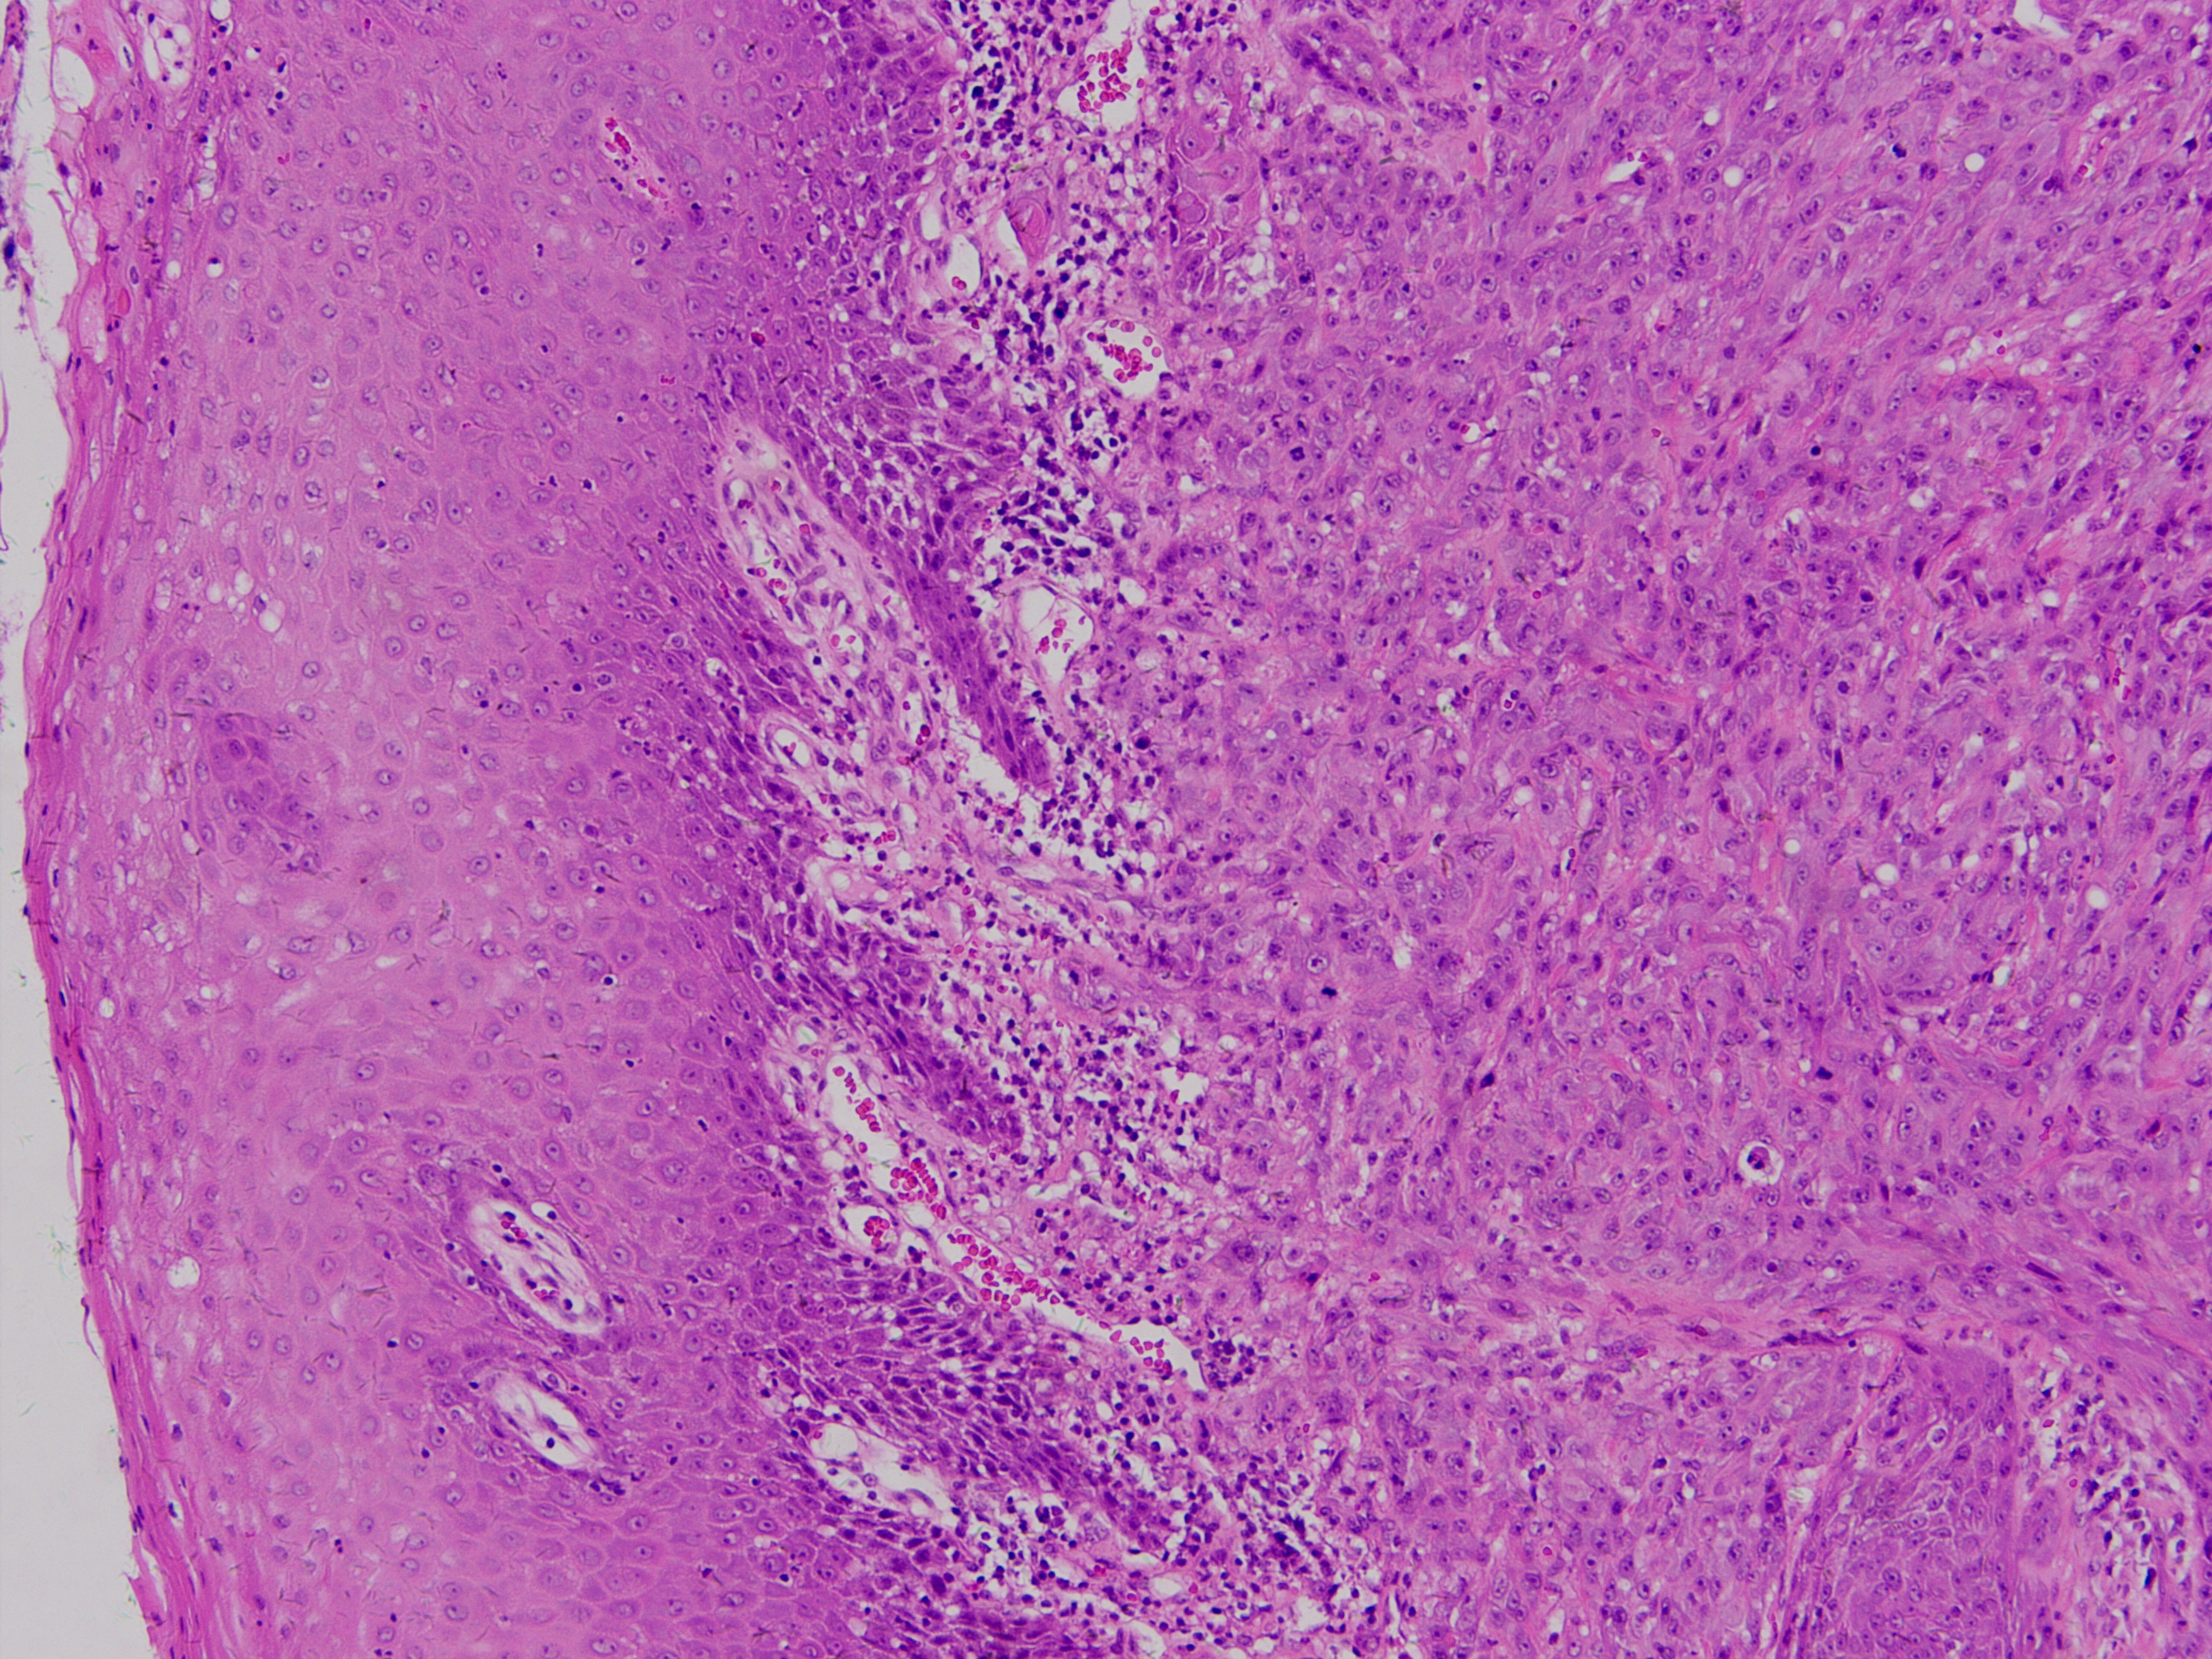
View 1: original magnification x100.
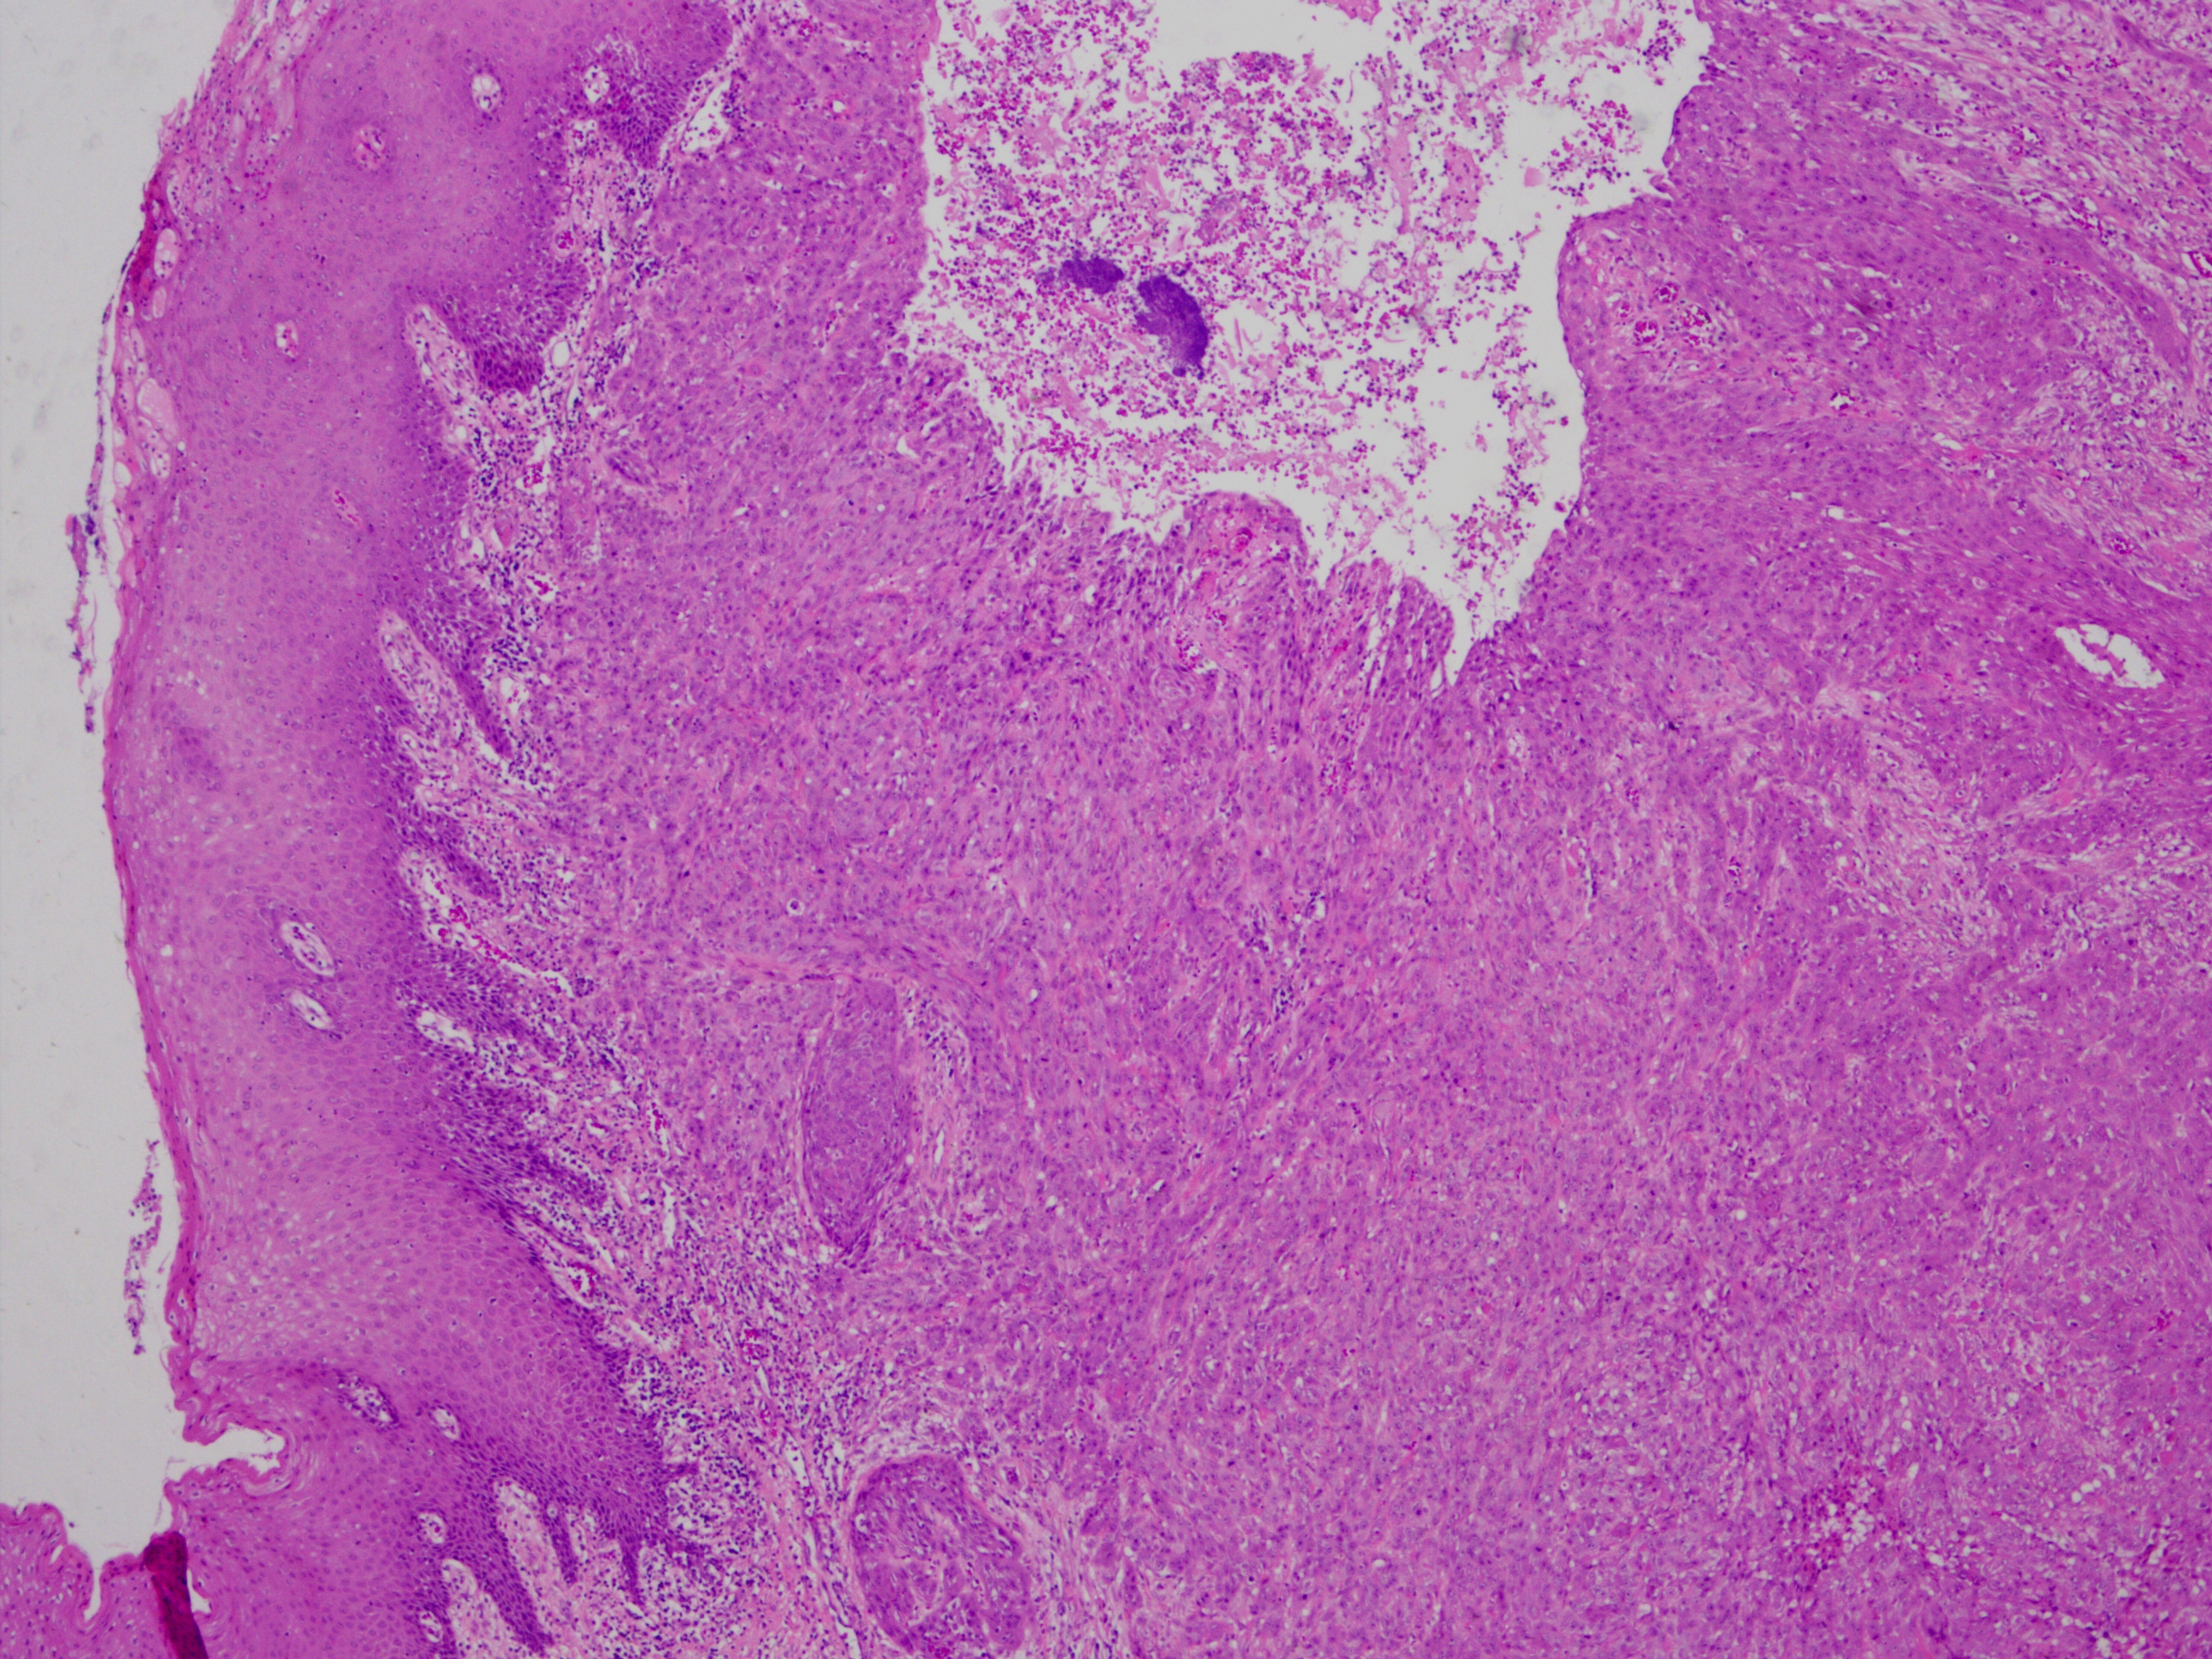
View 2: original magnification x40.
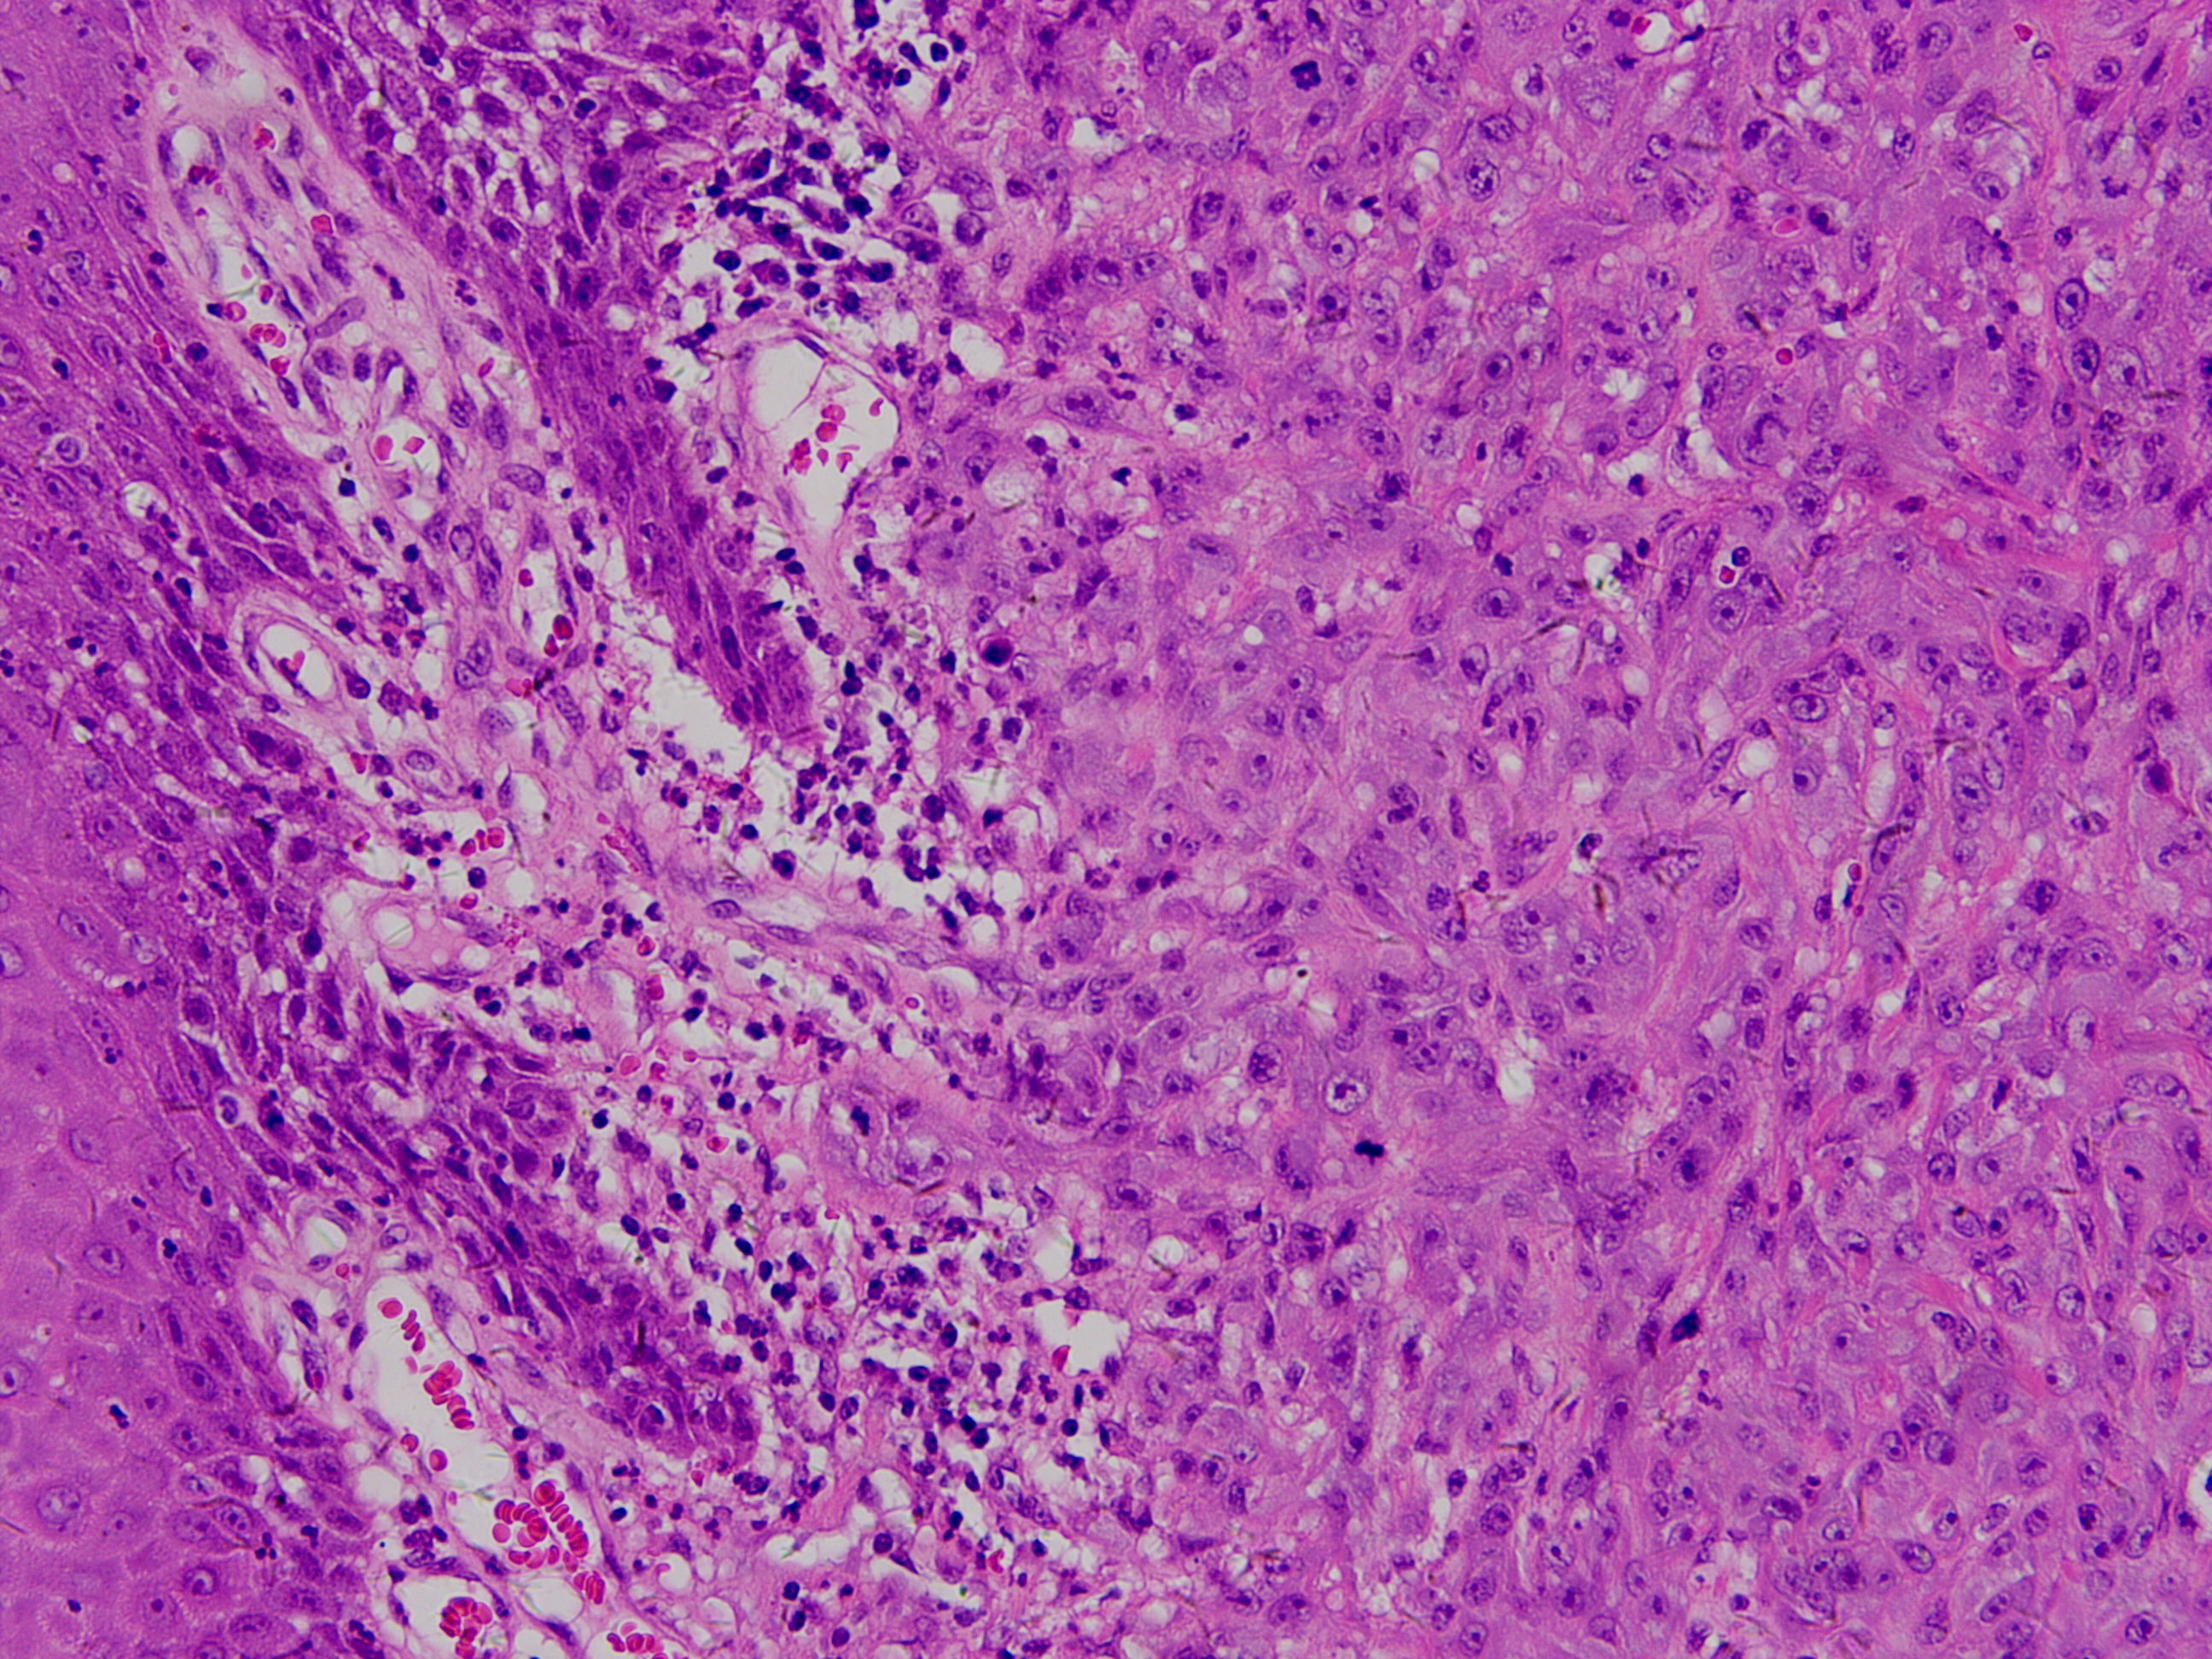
View 3: original magnification x200.
H&E section from the tongue showing the tumor.
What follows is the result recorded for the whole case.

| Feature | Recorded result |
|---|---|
| Diagnosis | squamous cell carcinoma |
| Differentiation | moderately differentiated |